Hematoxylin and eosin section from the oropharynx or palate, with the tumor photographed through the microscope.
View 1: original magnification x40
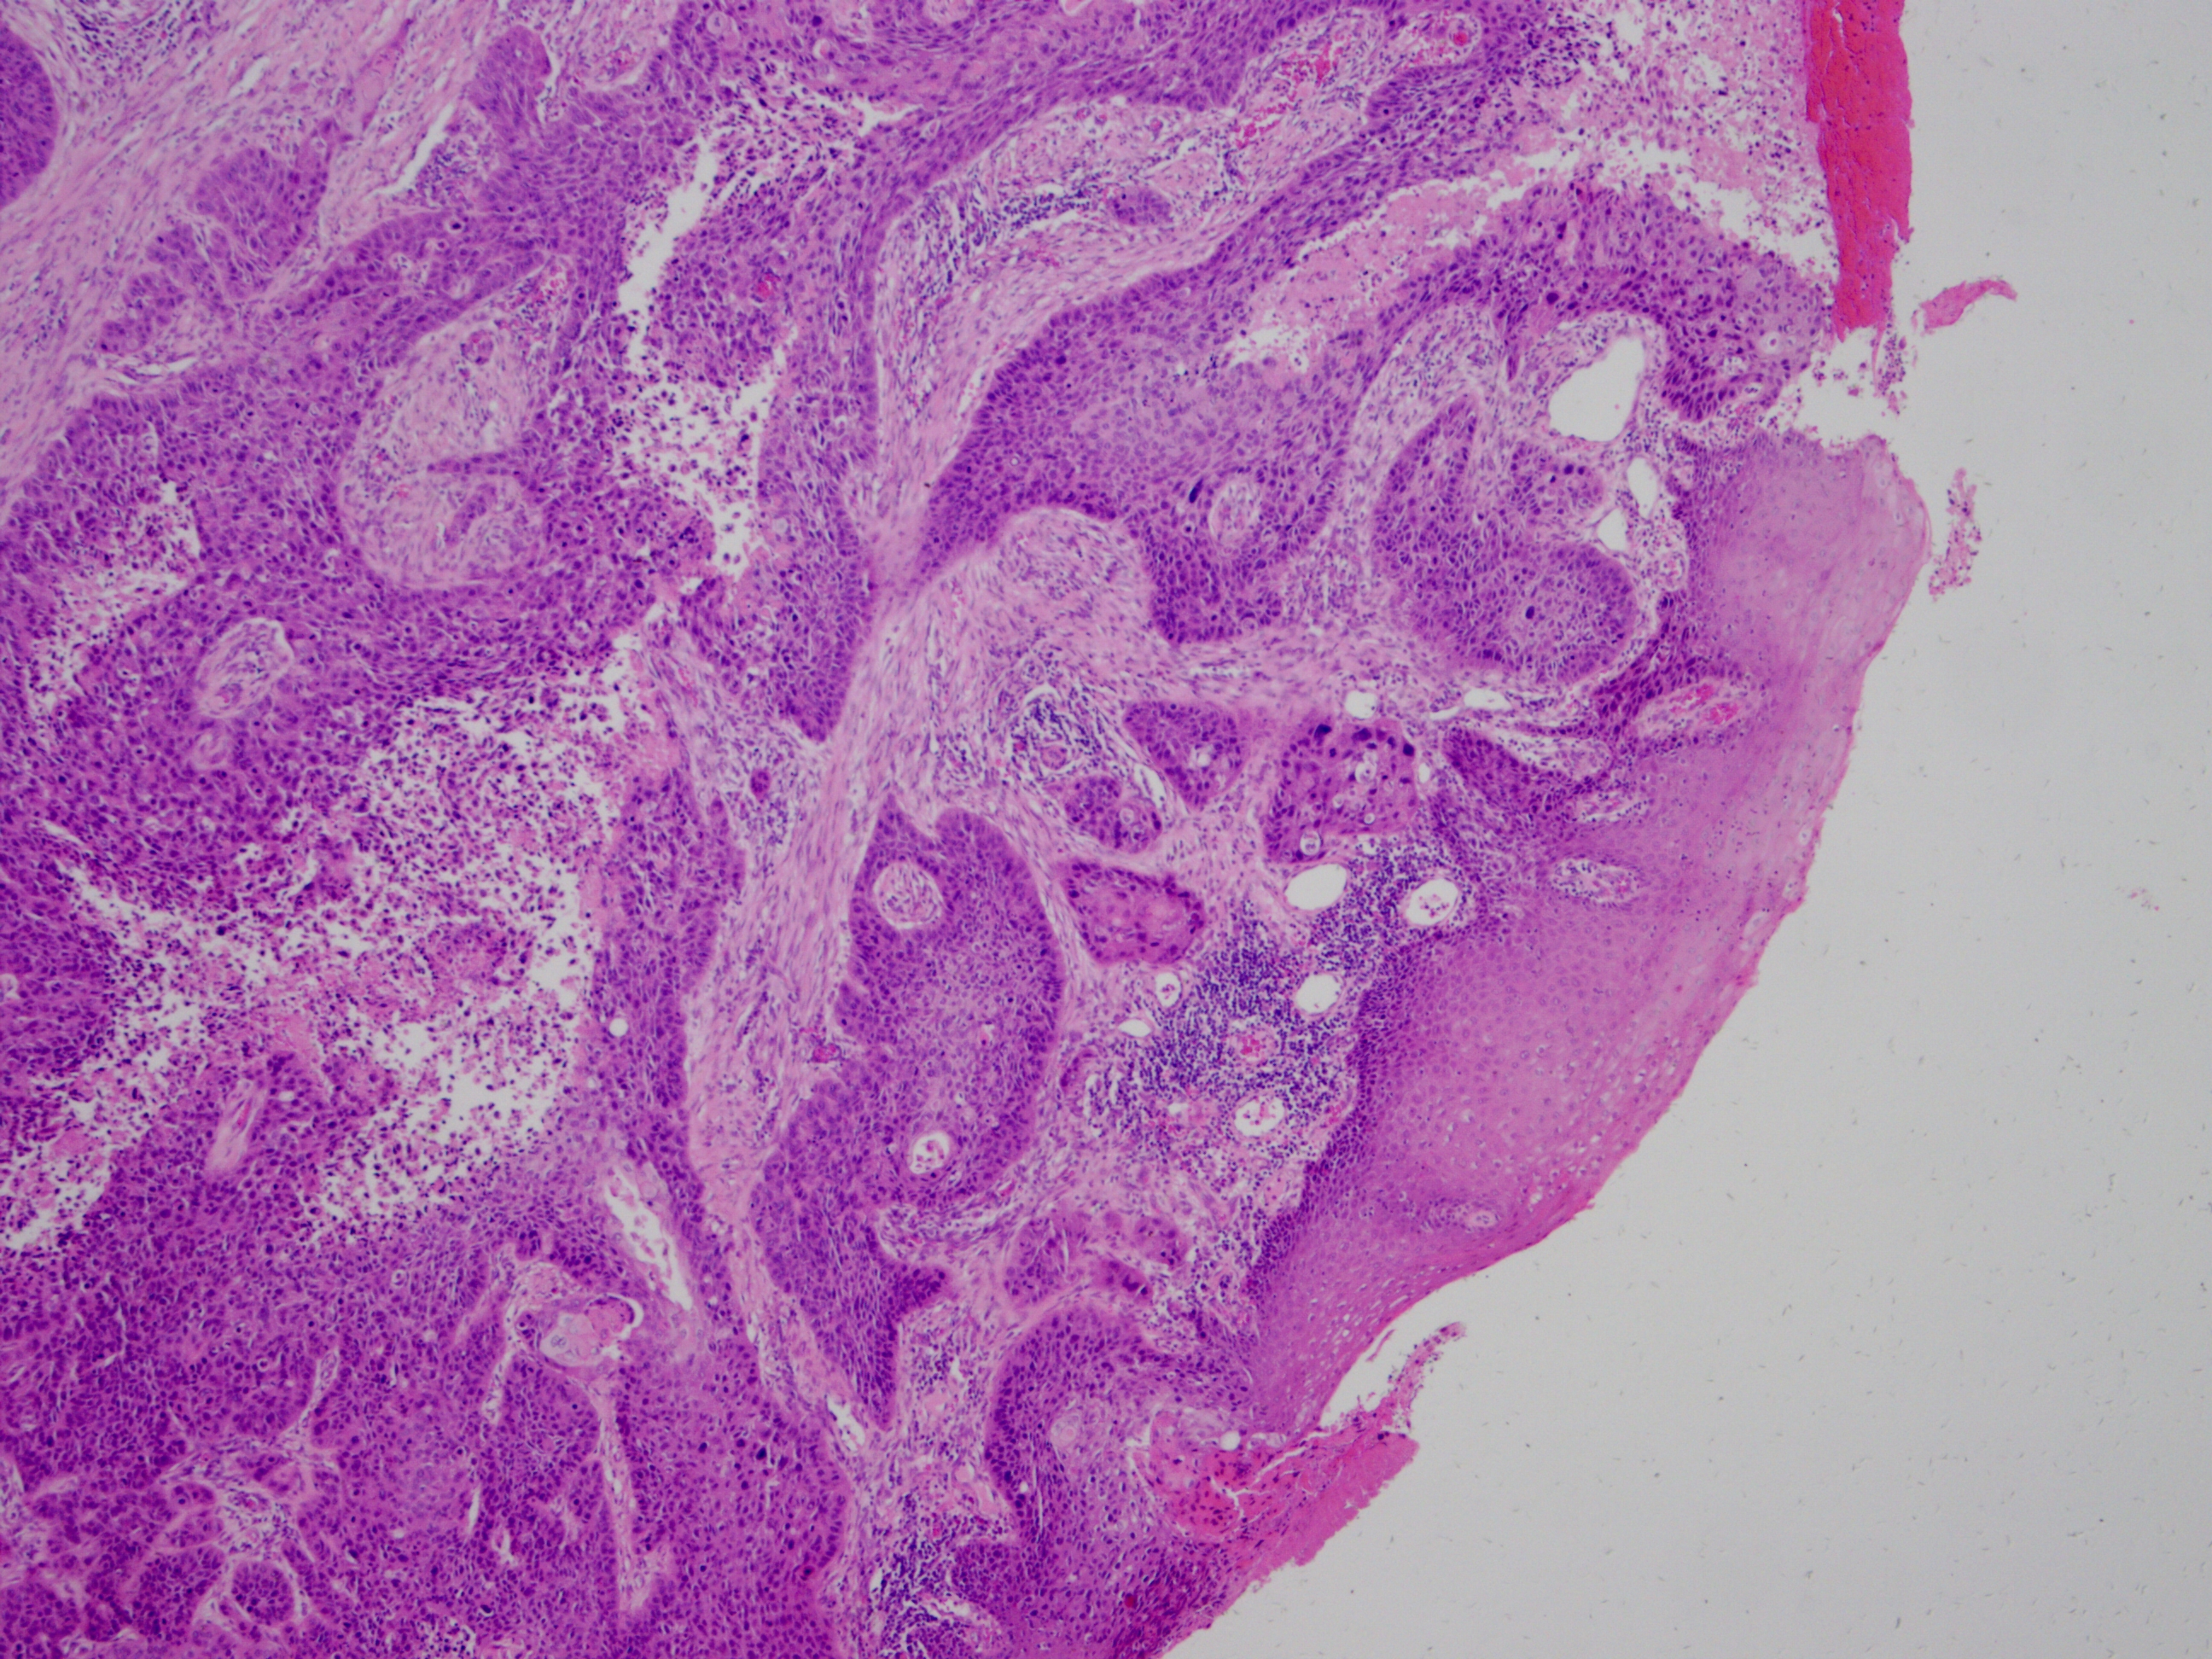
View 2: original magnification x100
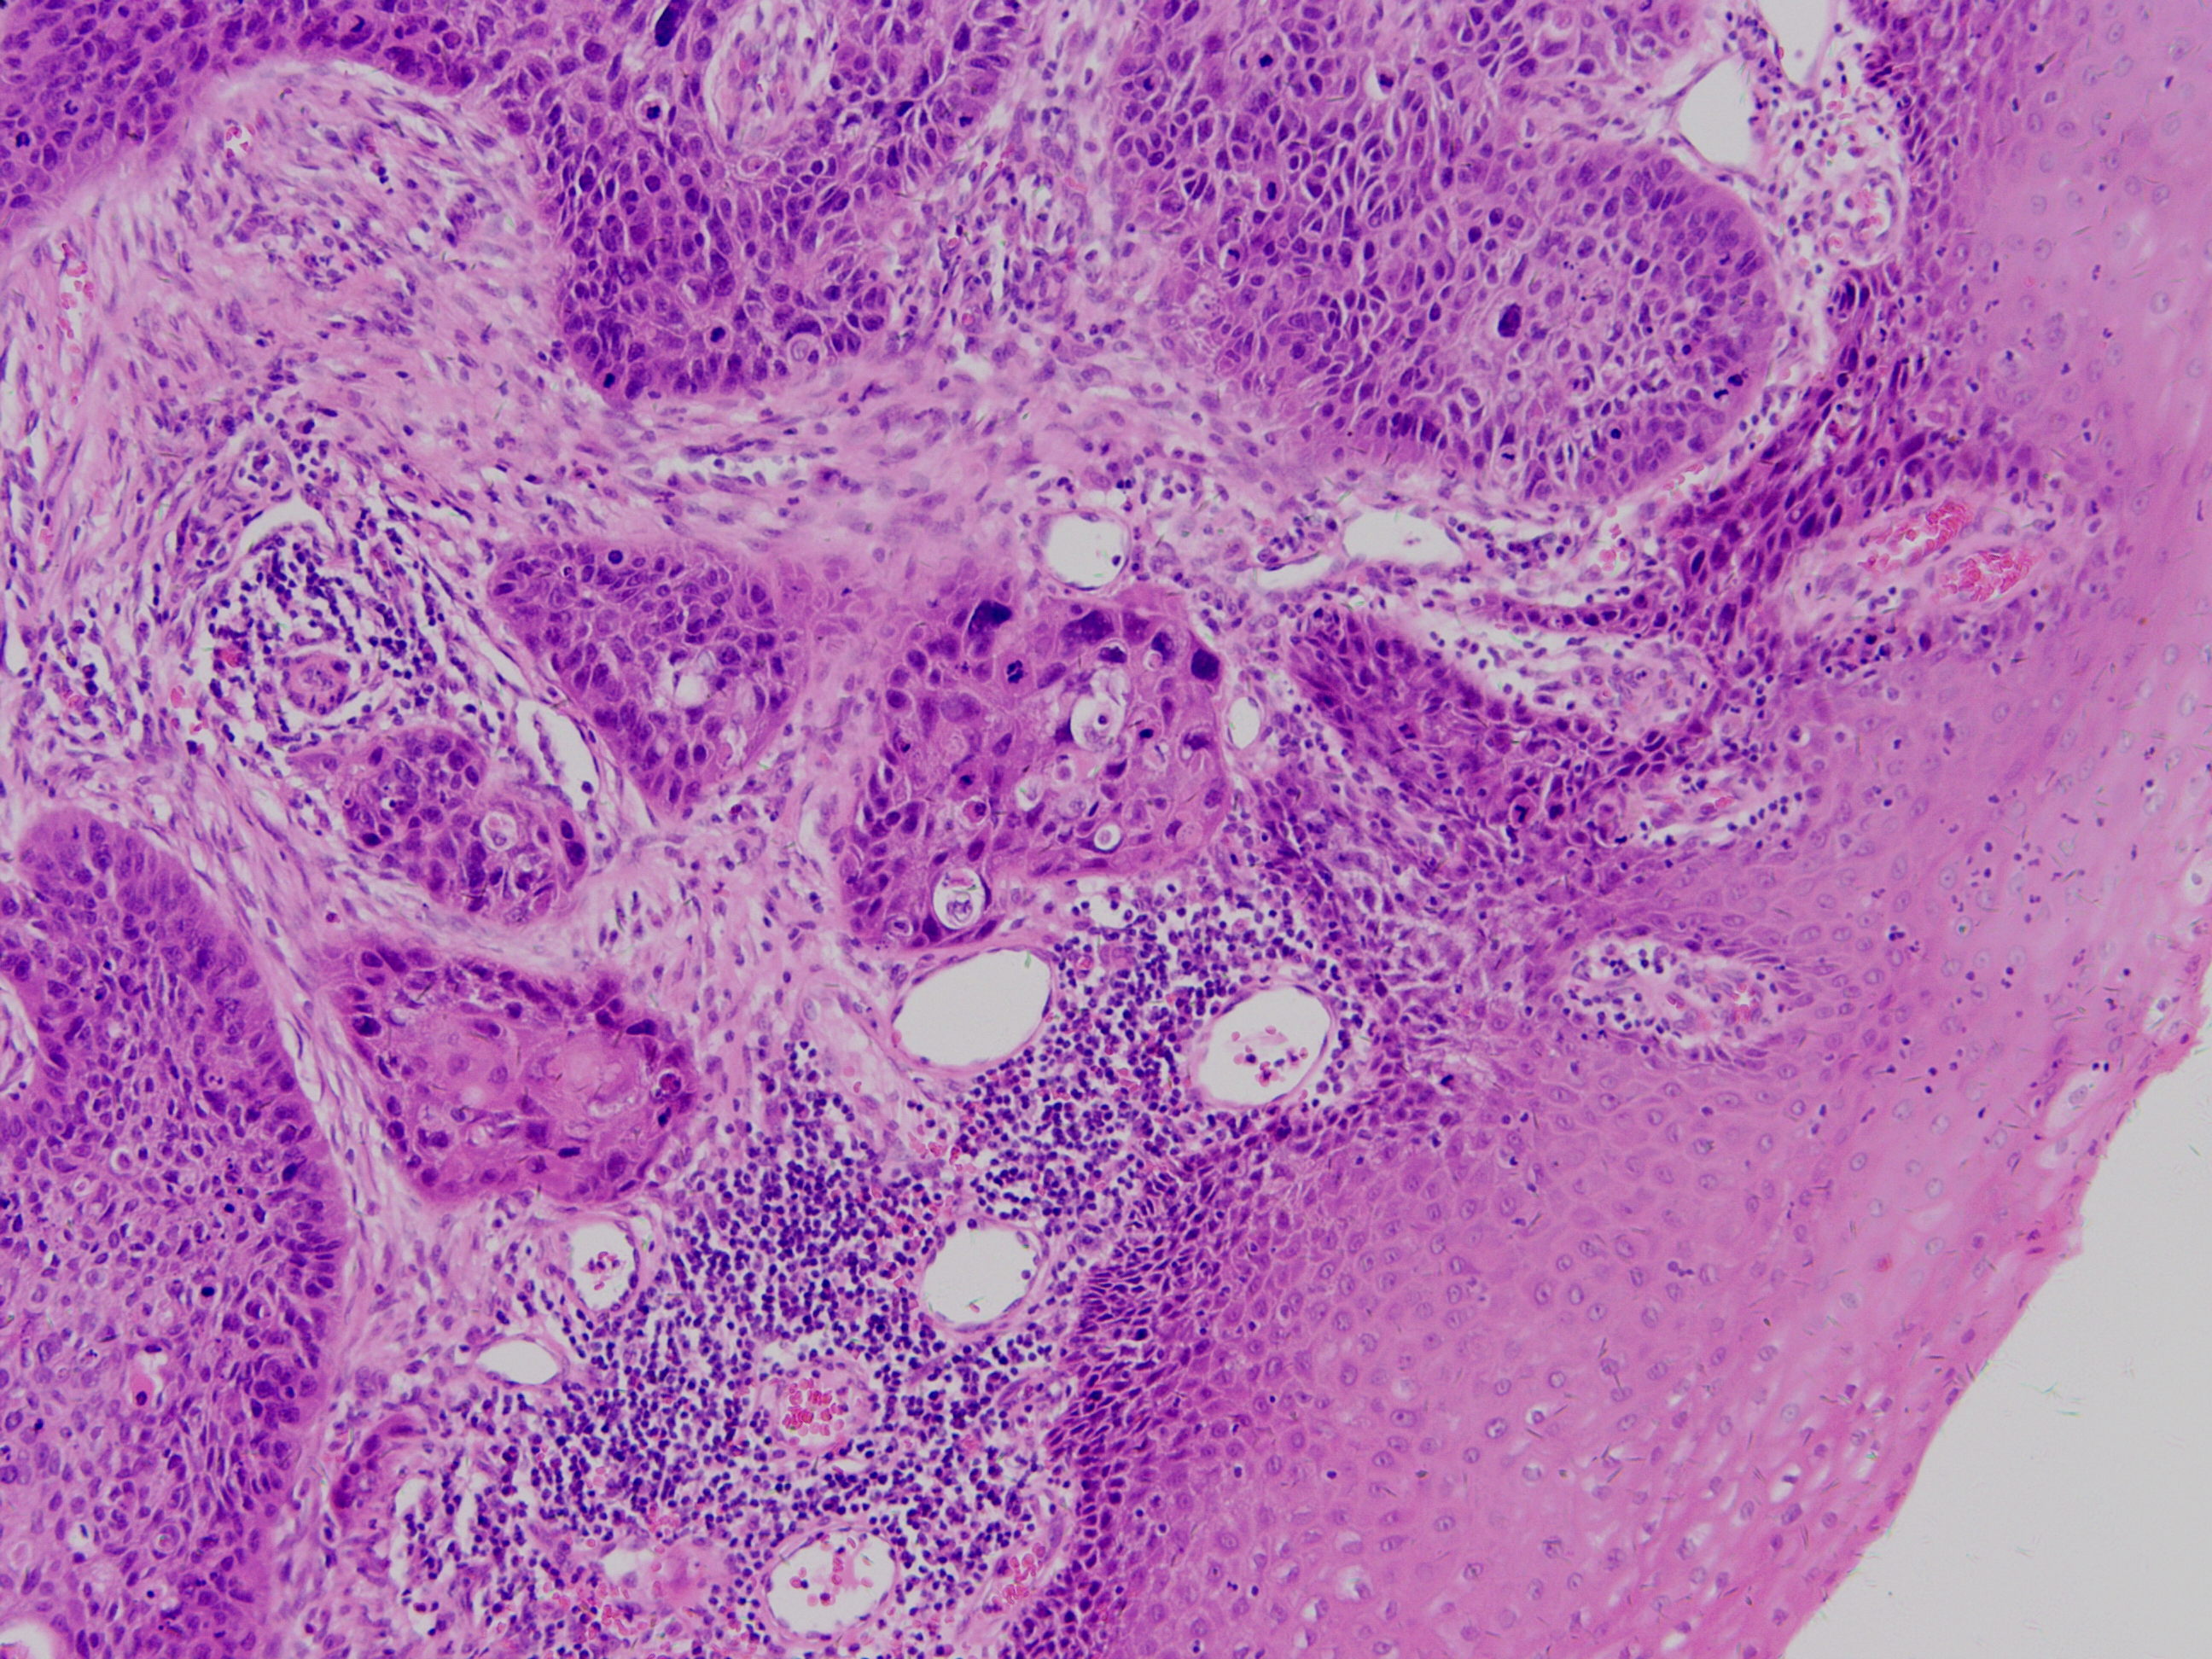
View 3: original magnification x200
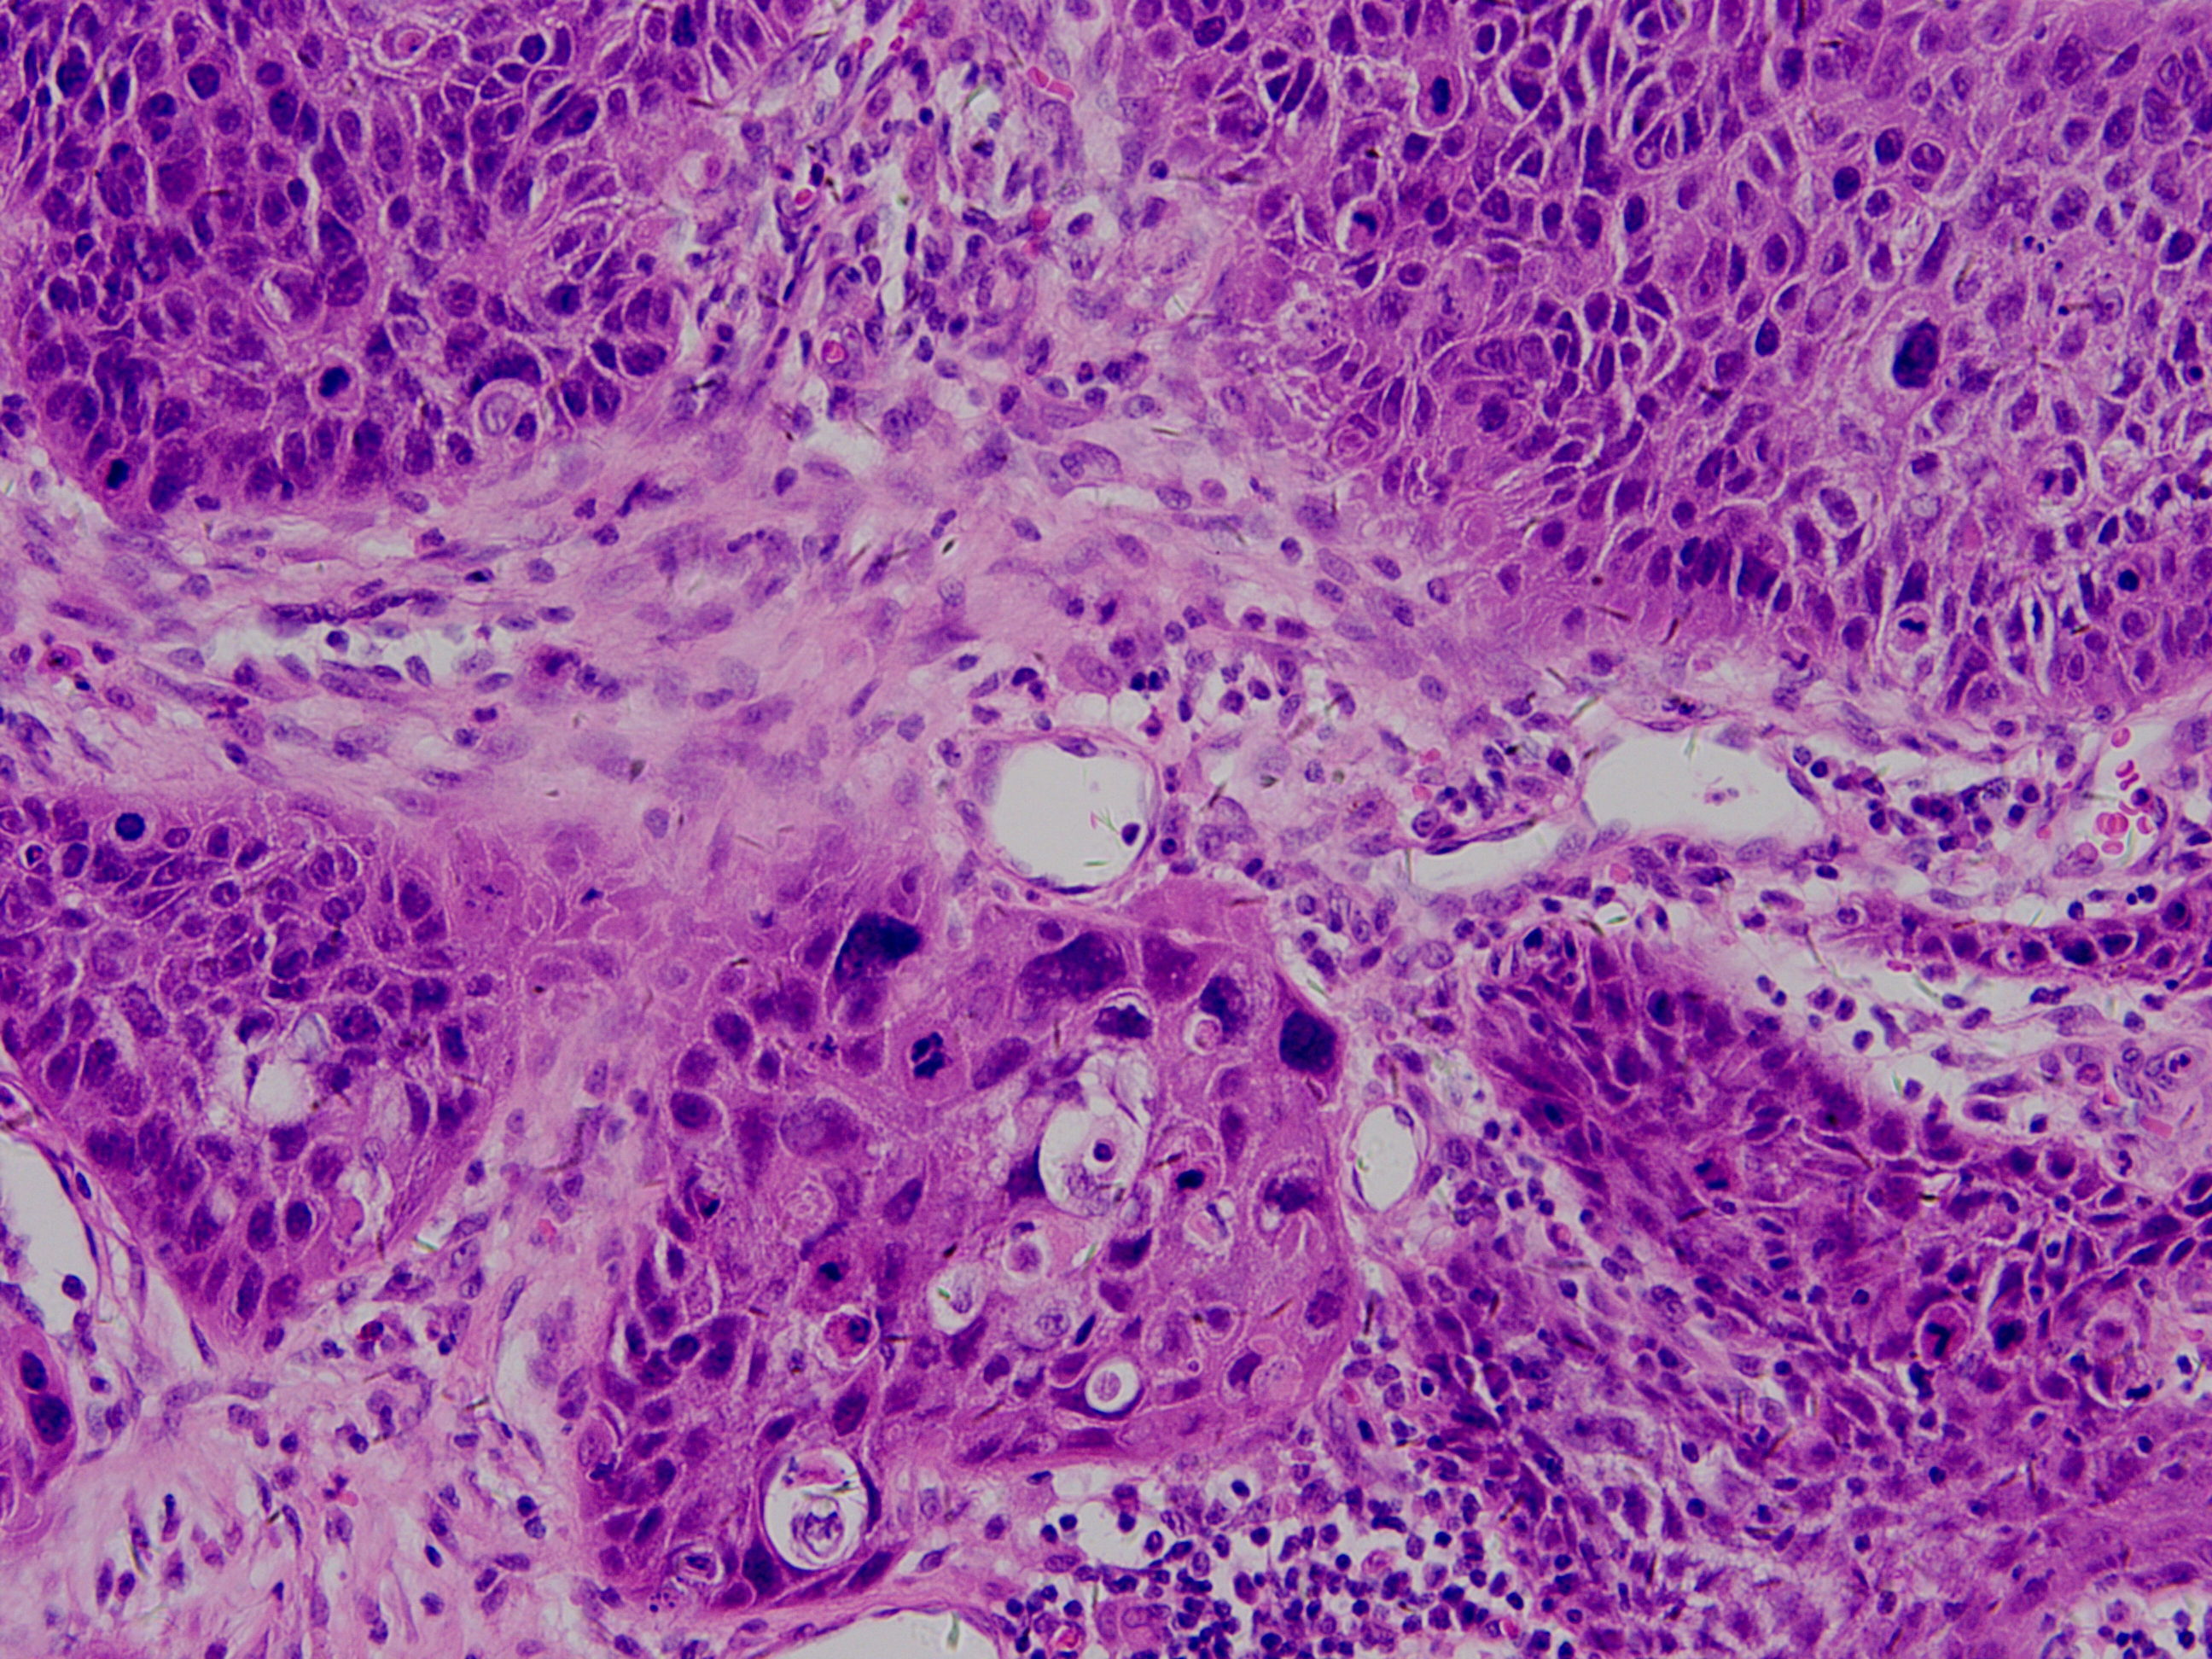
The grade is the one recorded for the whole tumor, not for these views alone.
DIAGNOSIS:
Squamous cell carcinoma, moderately differentiated.